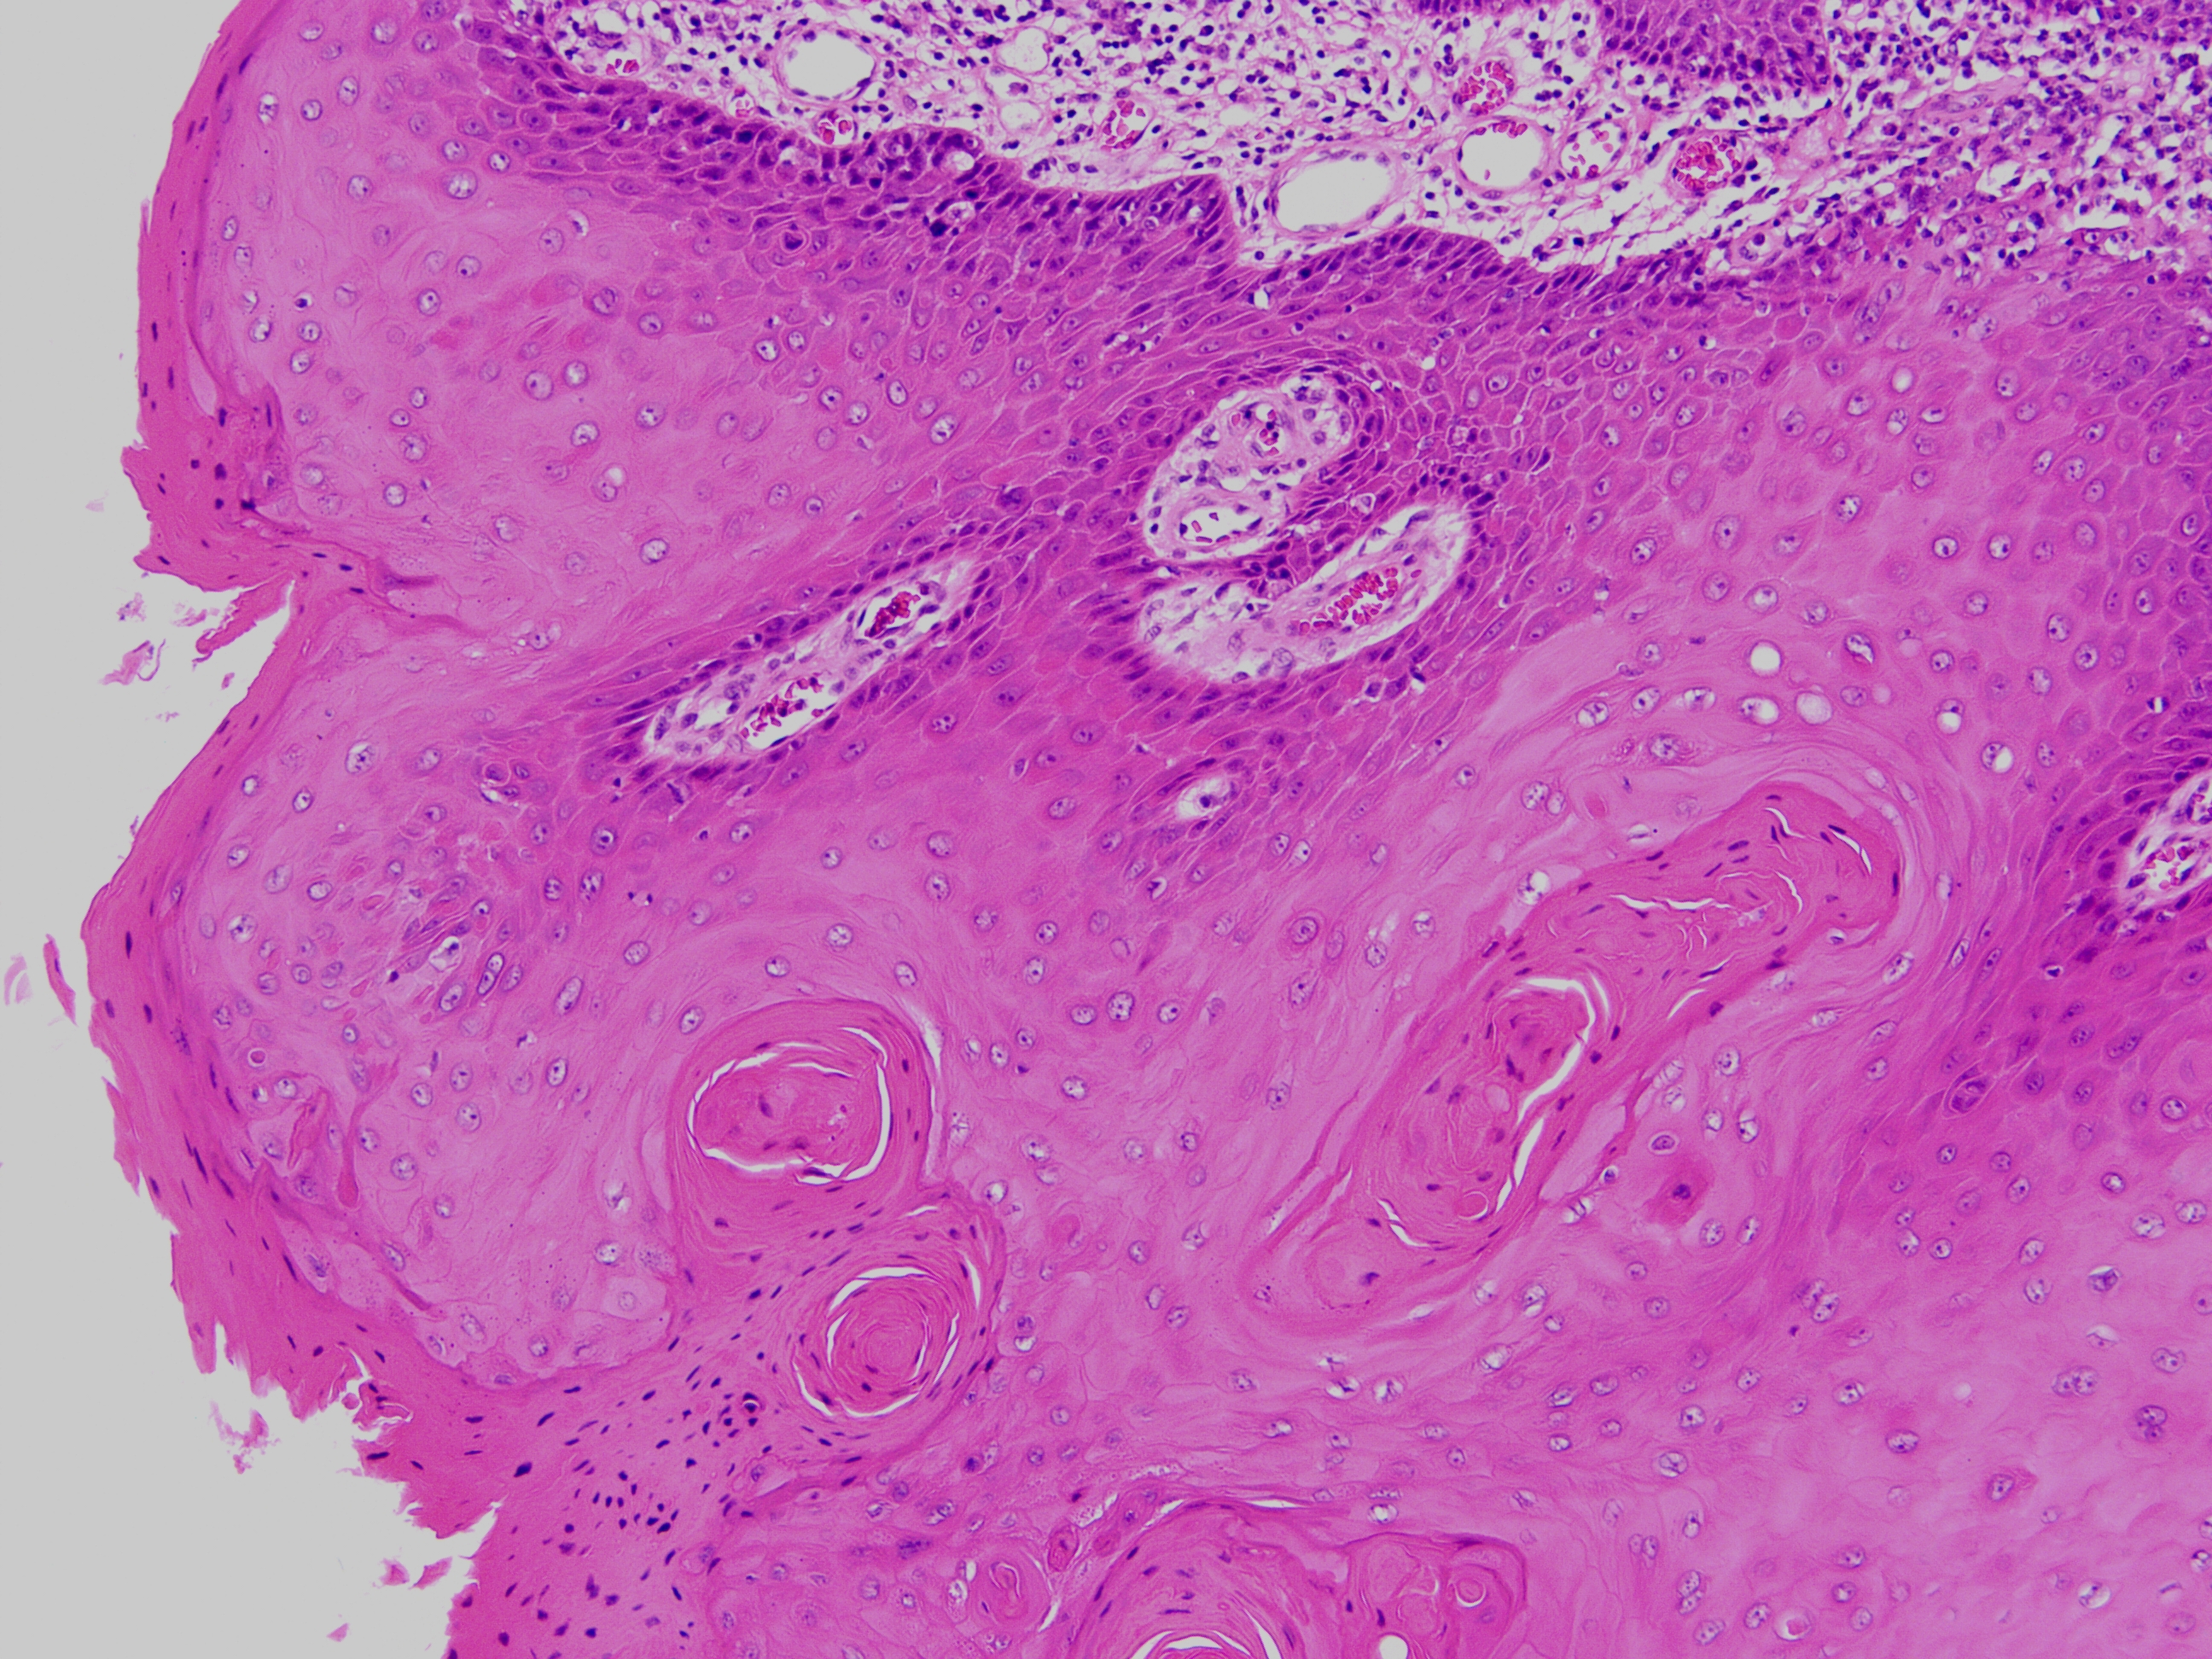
Above: original magnification x100.
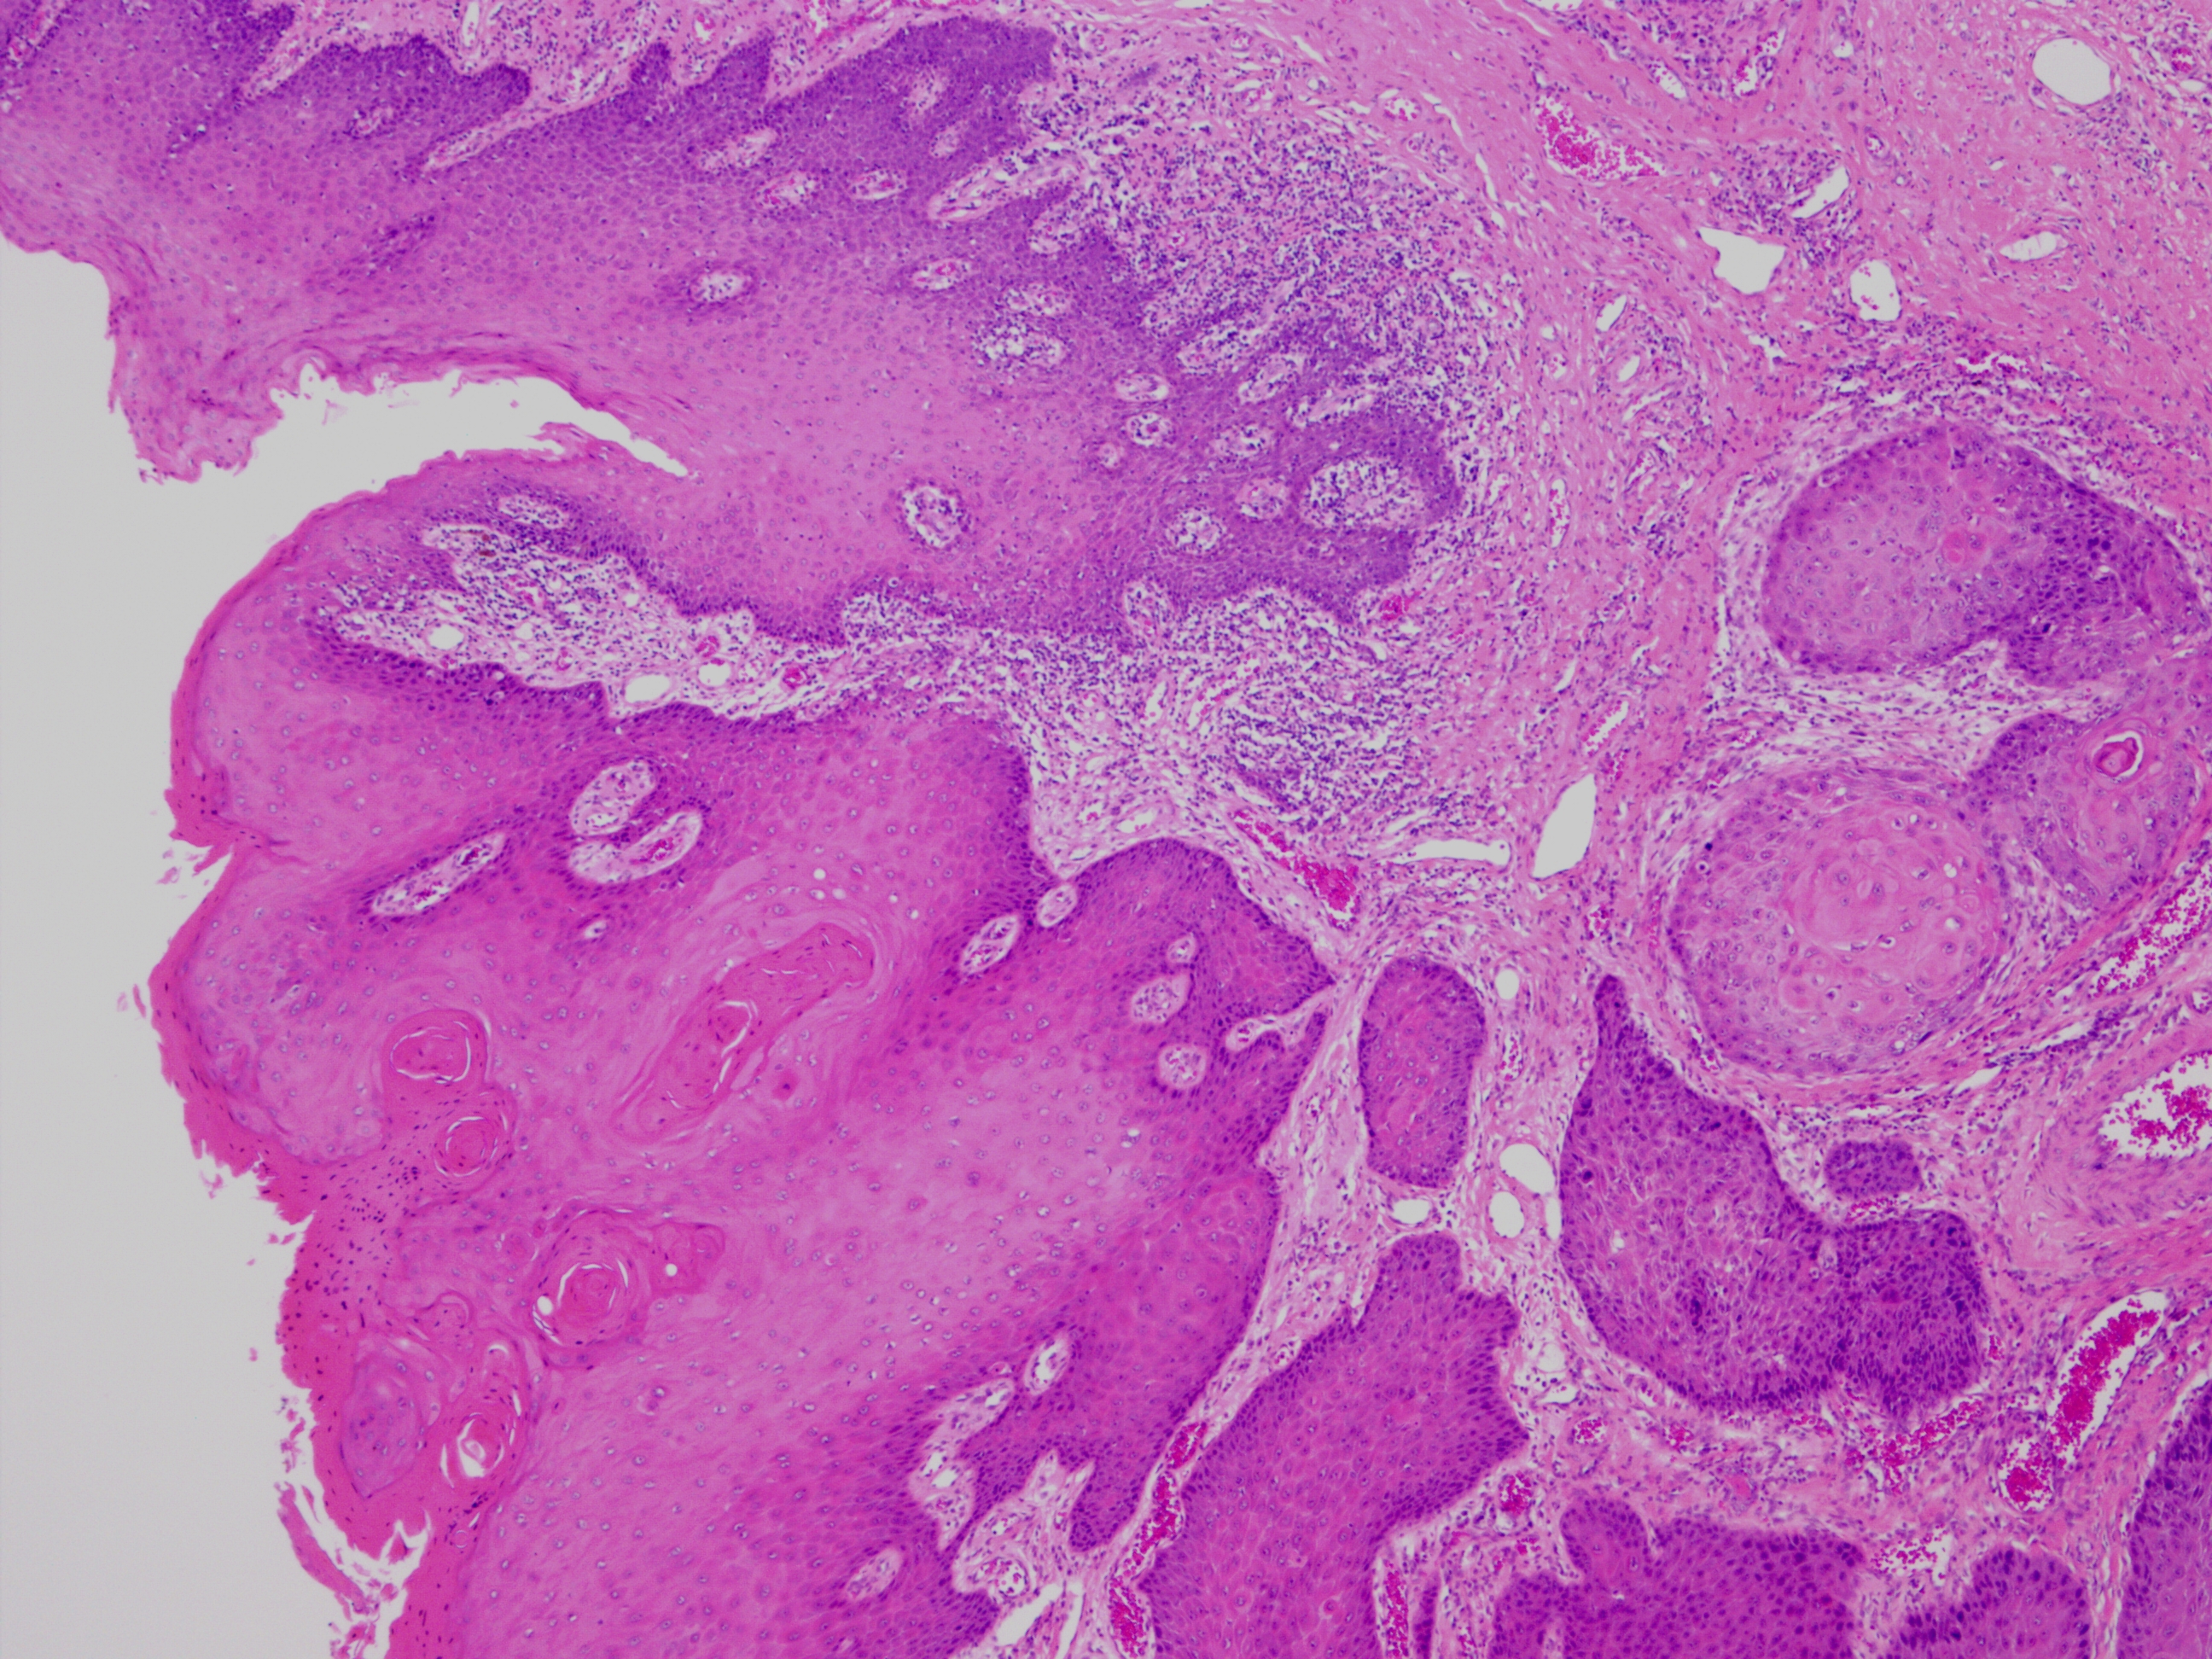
Above: original magnification x40.
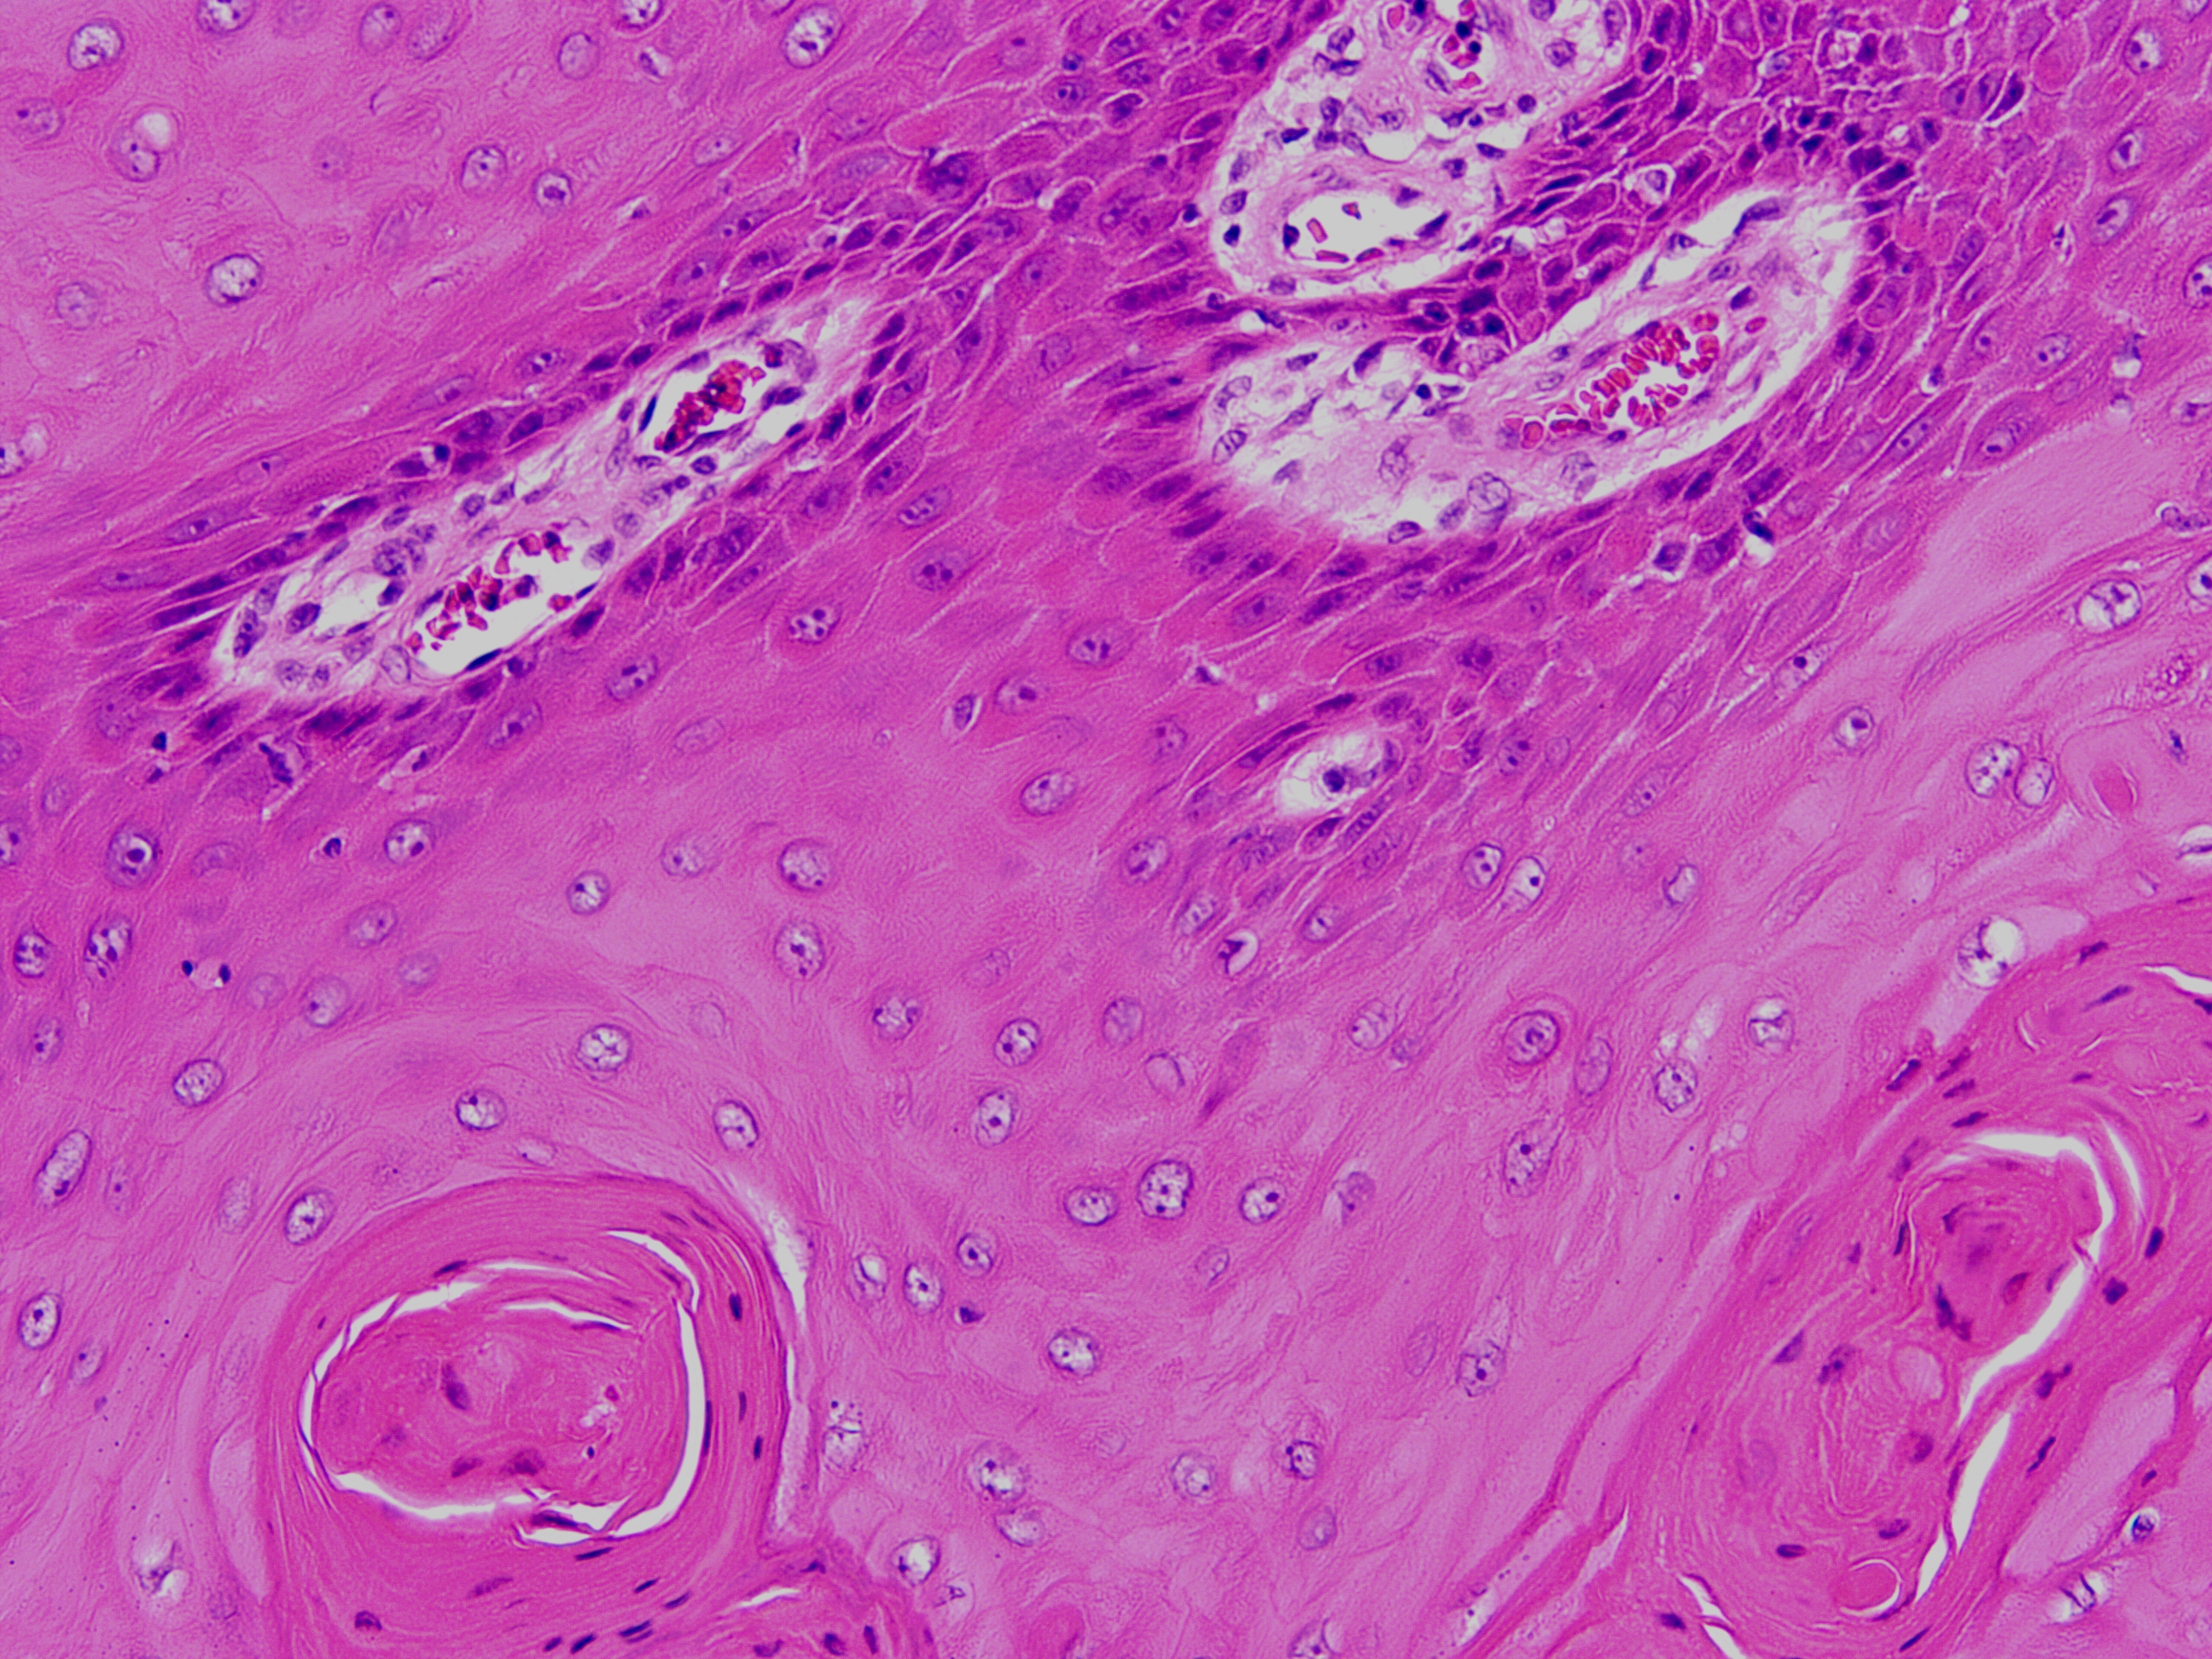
Above: original magnification x200.
Three views of one area: a lesion removed from the tongue, stained with H&E, showing the lesion.
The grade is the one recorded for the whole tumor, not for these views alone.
The recorded diagnosis is moderately differentiated squamous cell carcinoma of the tongue.